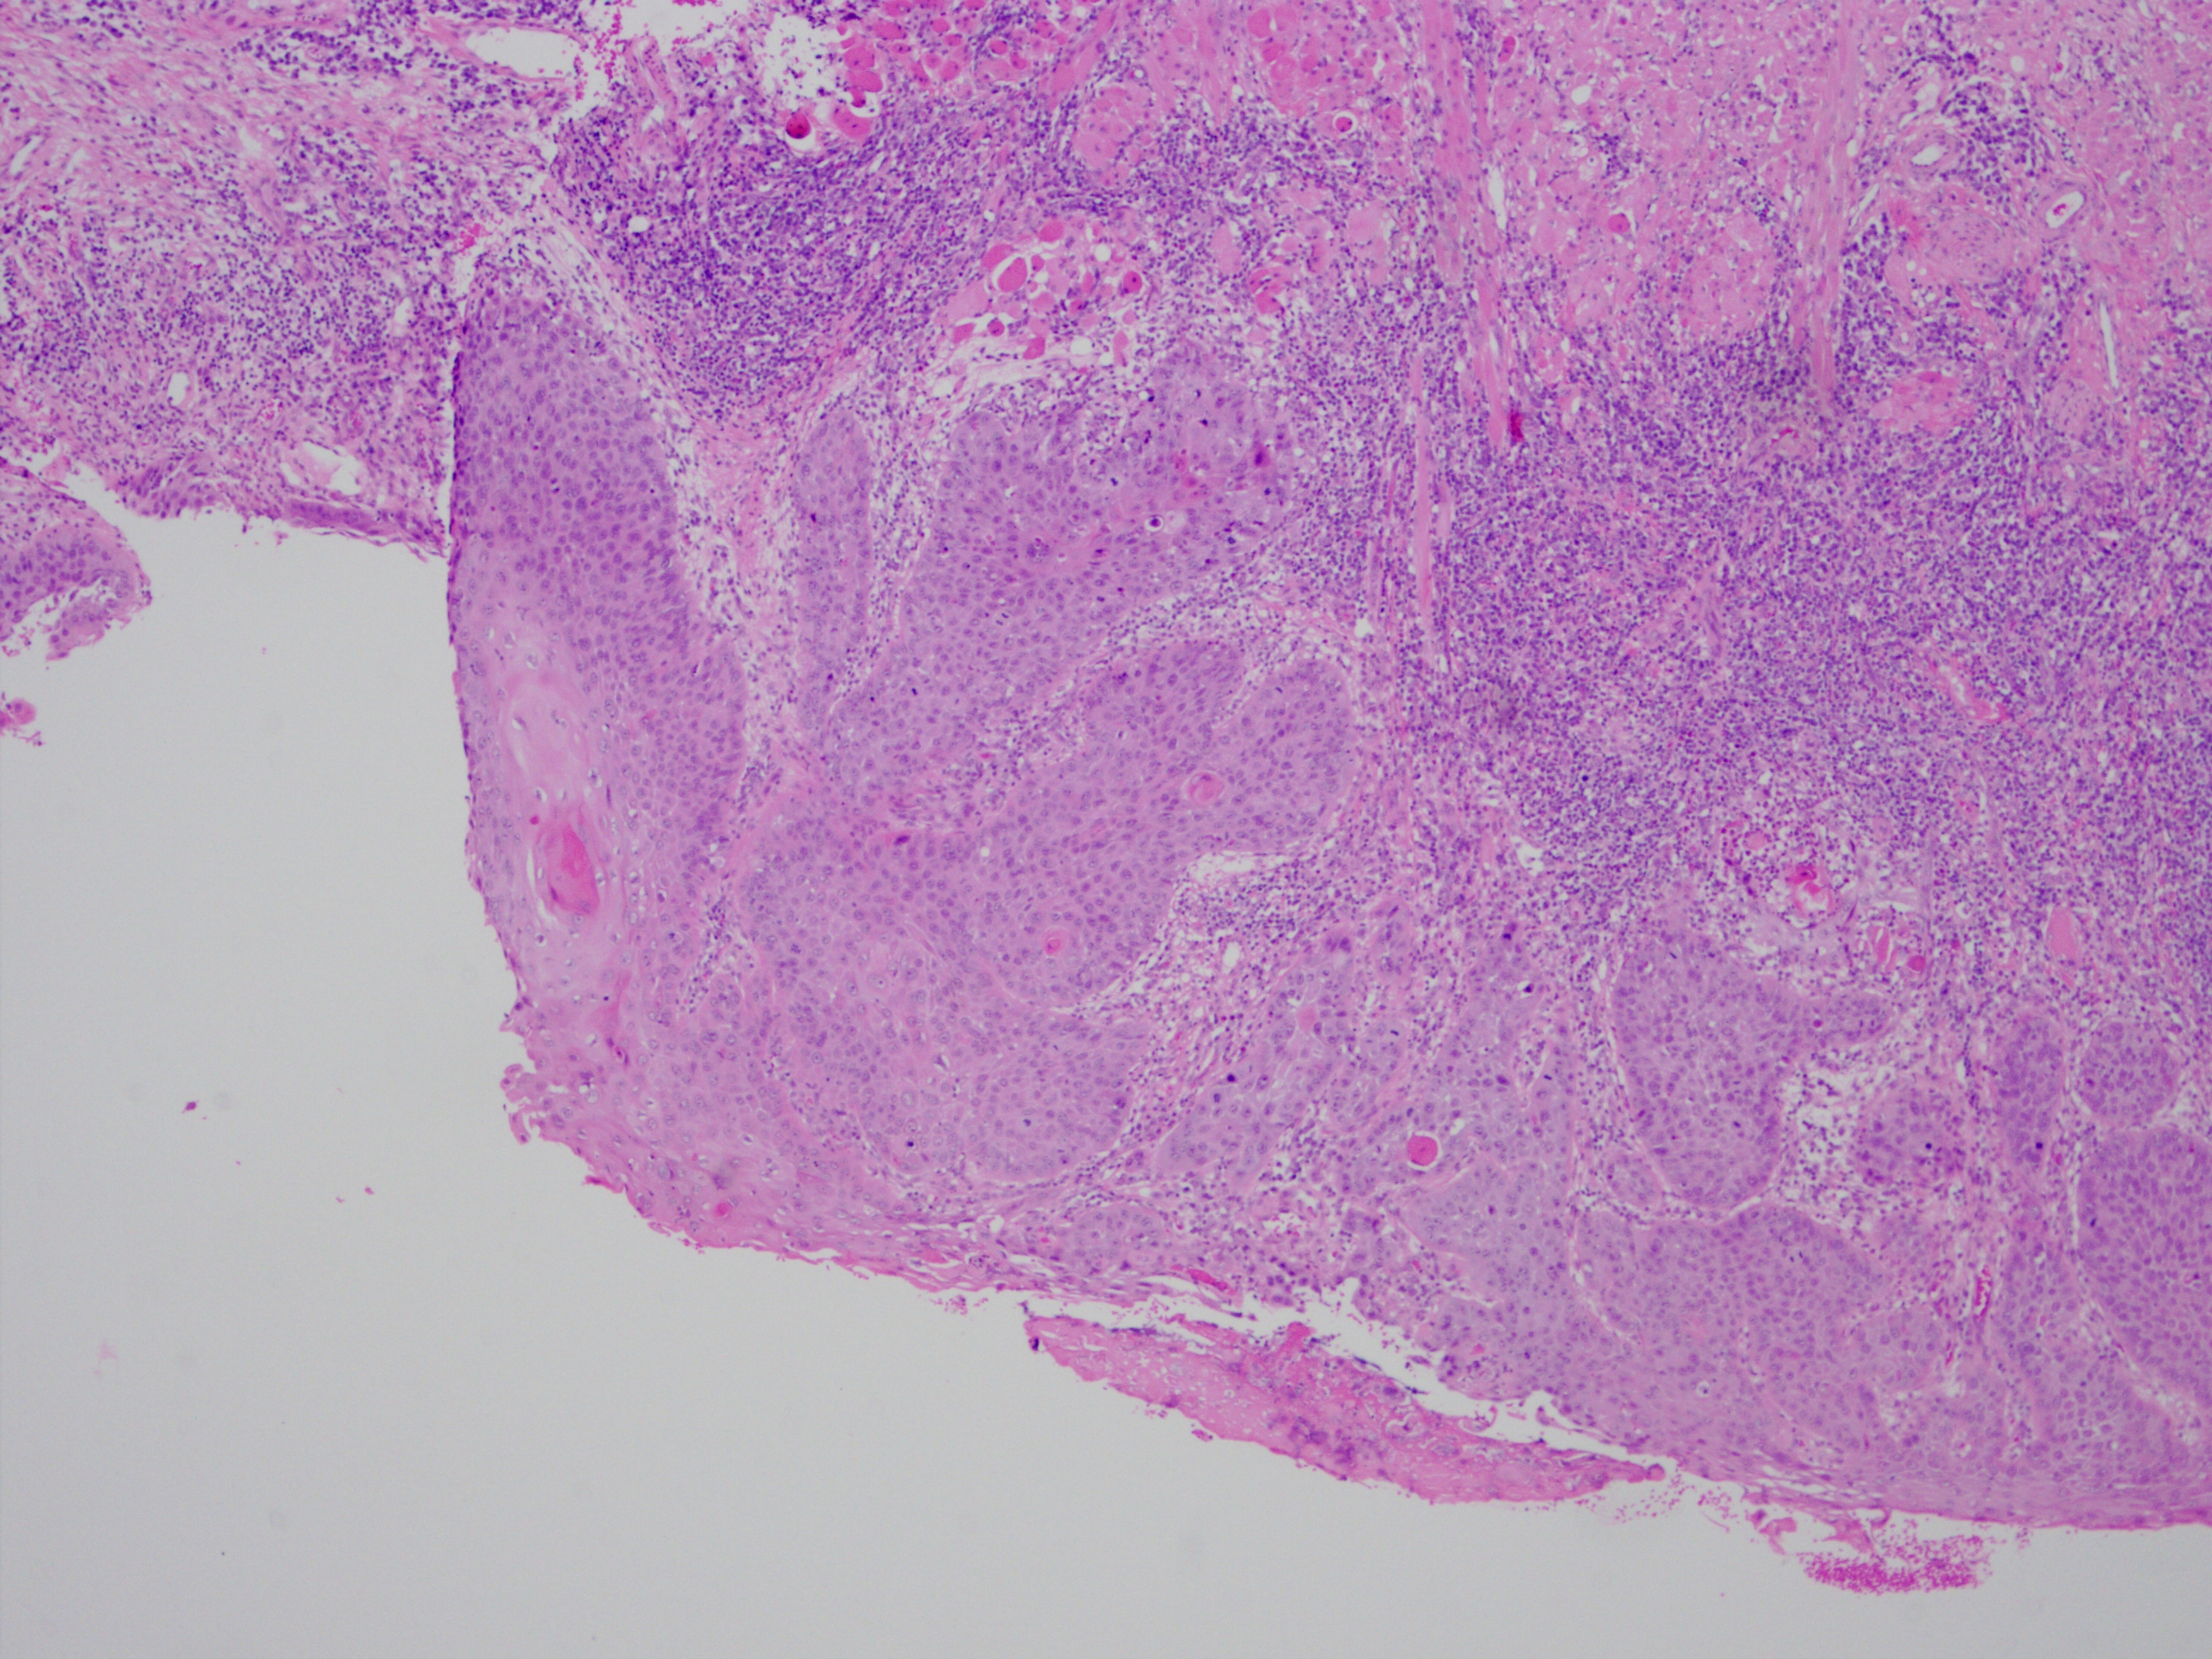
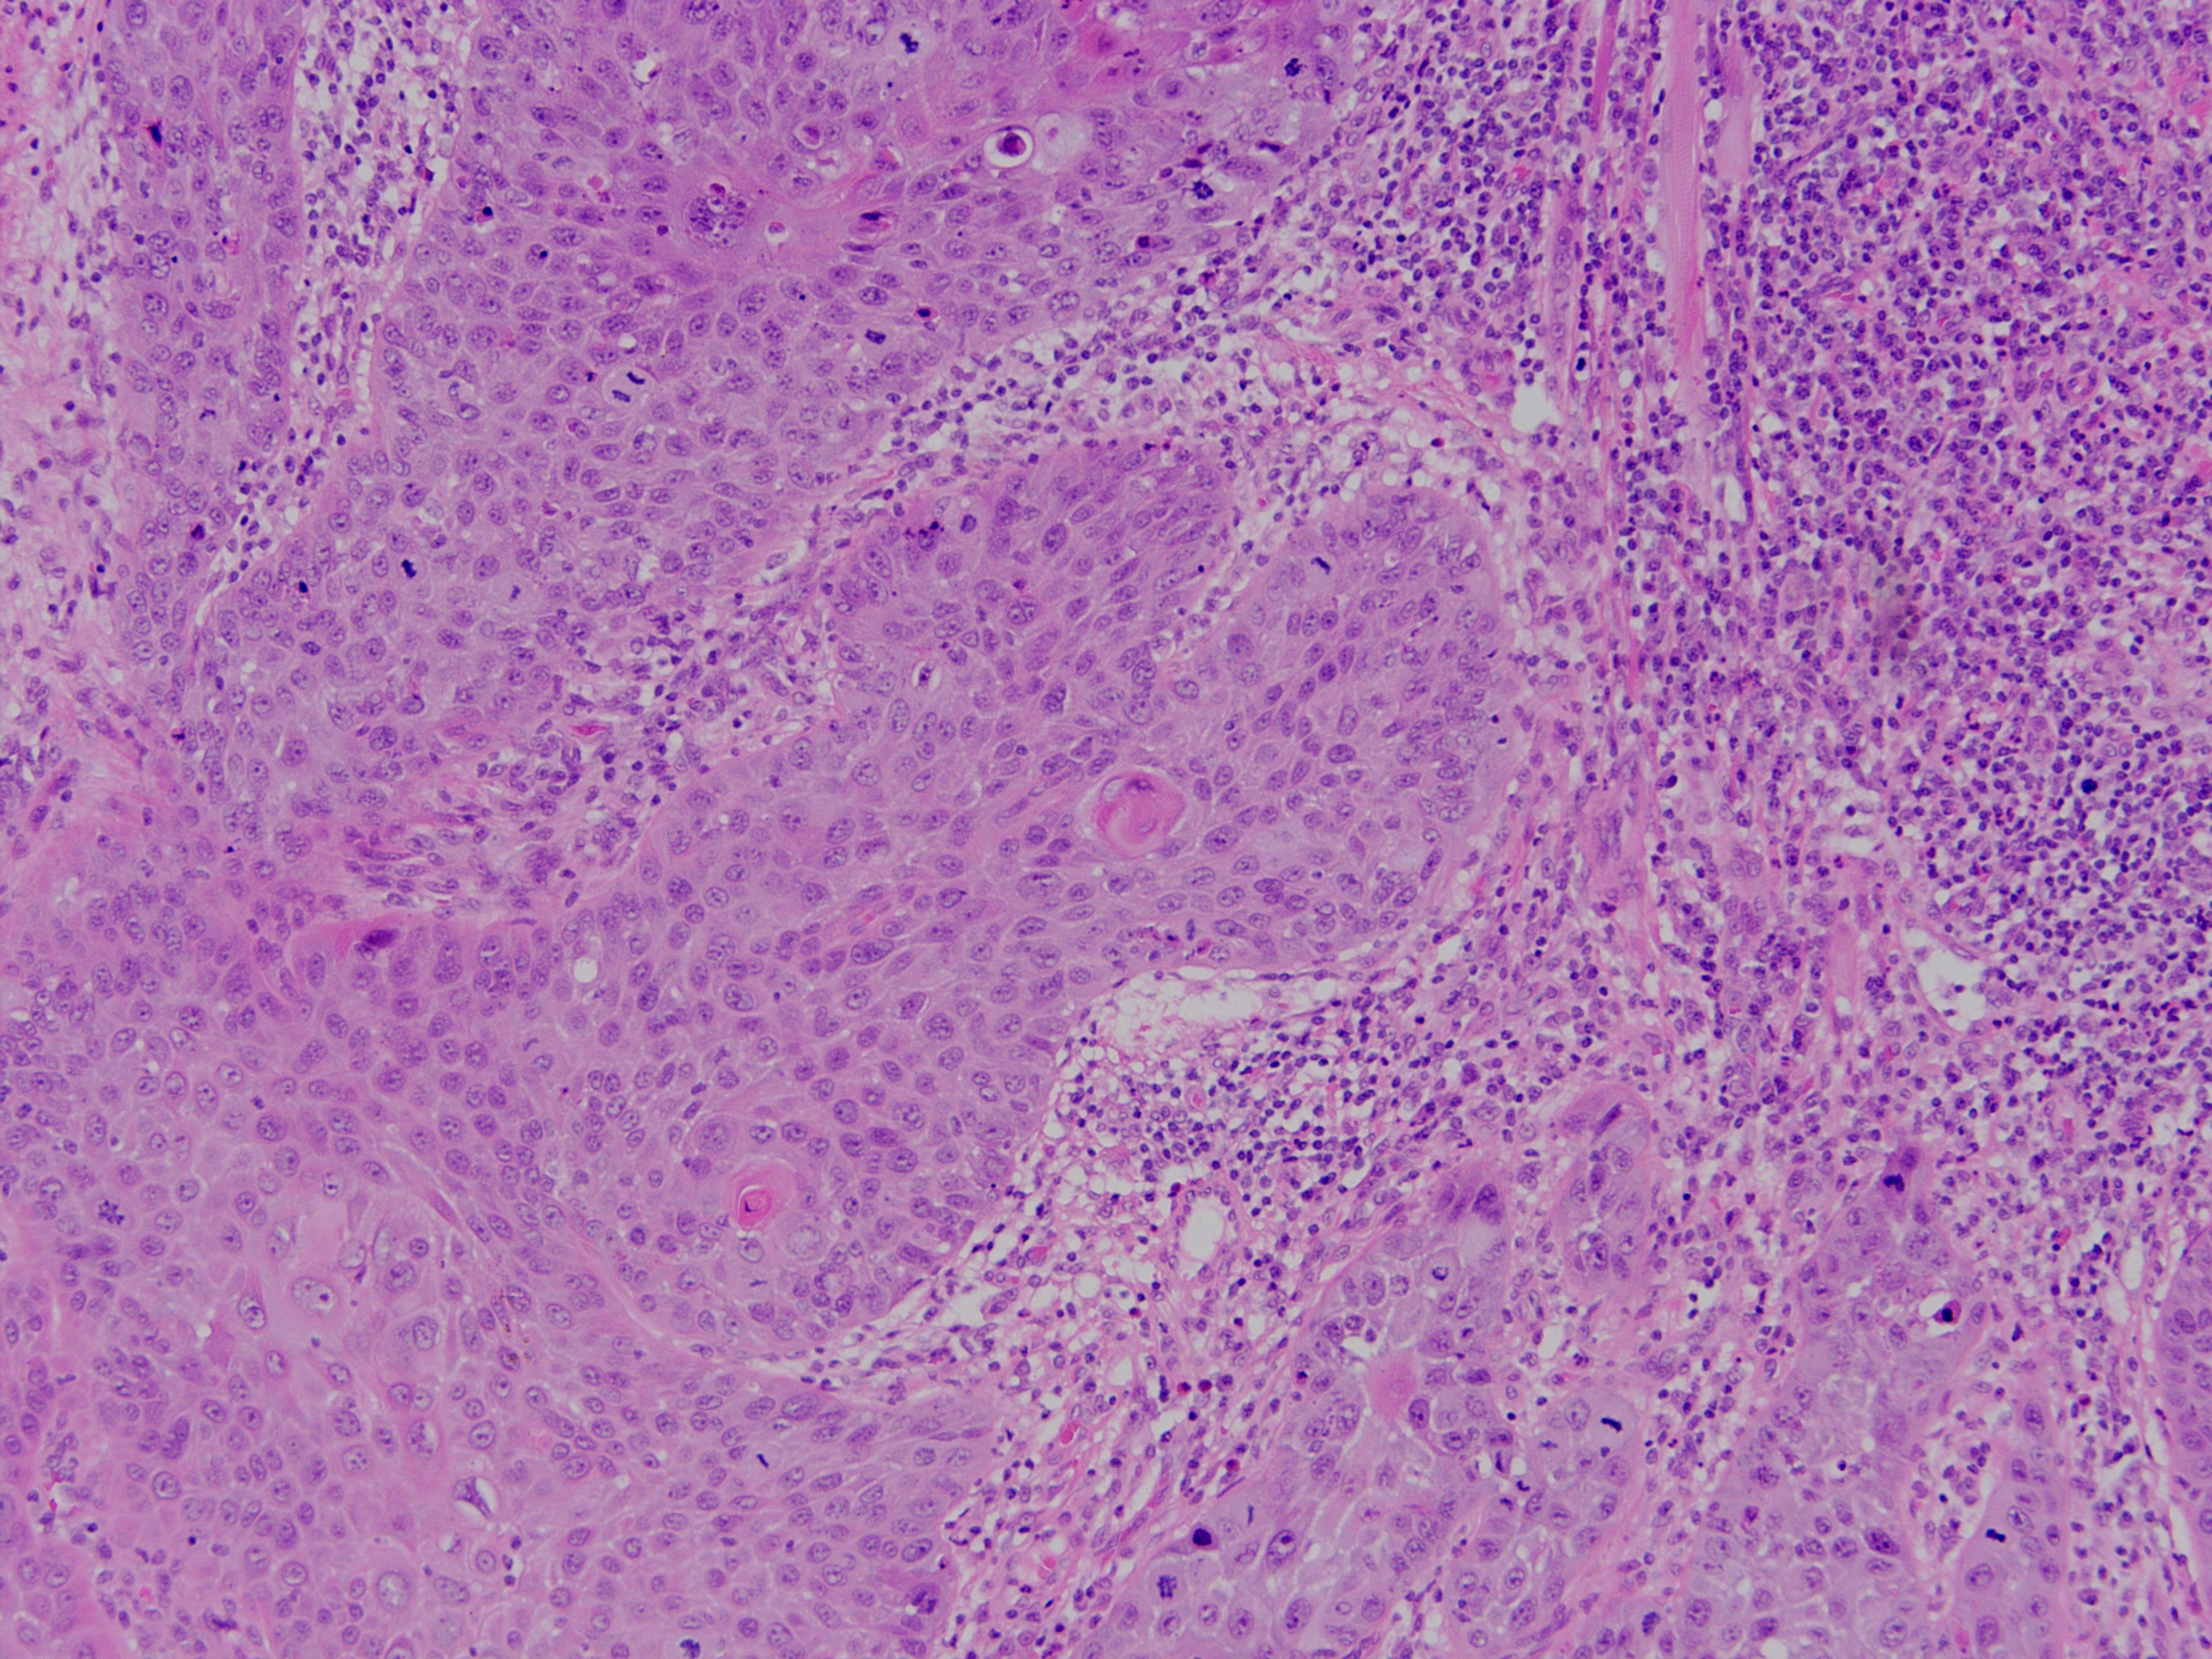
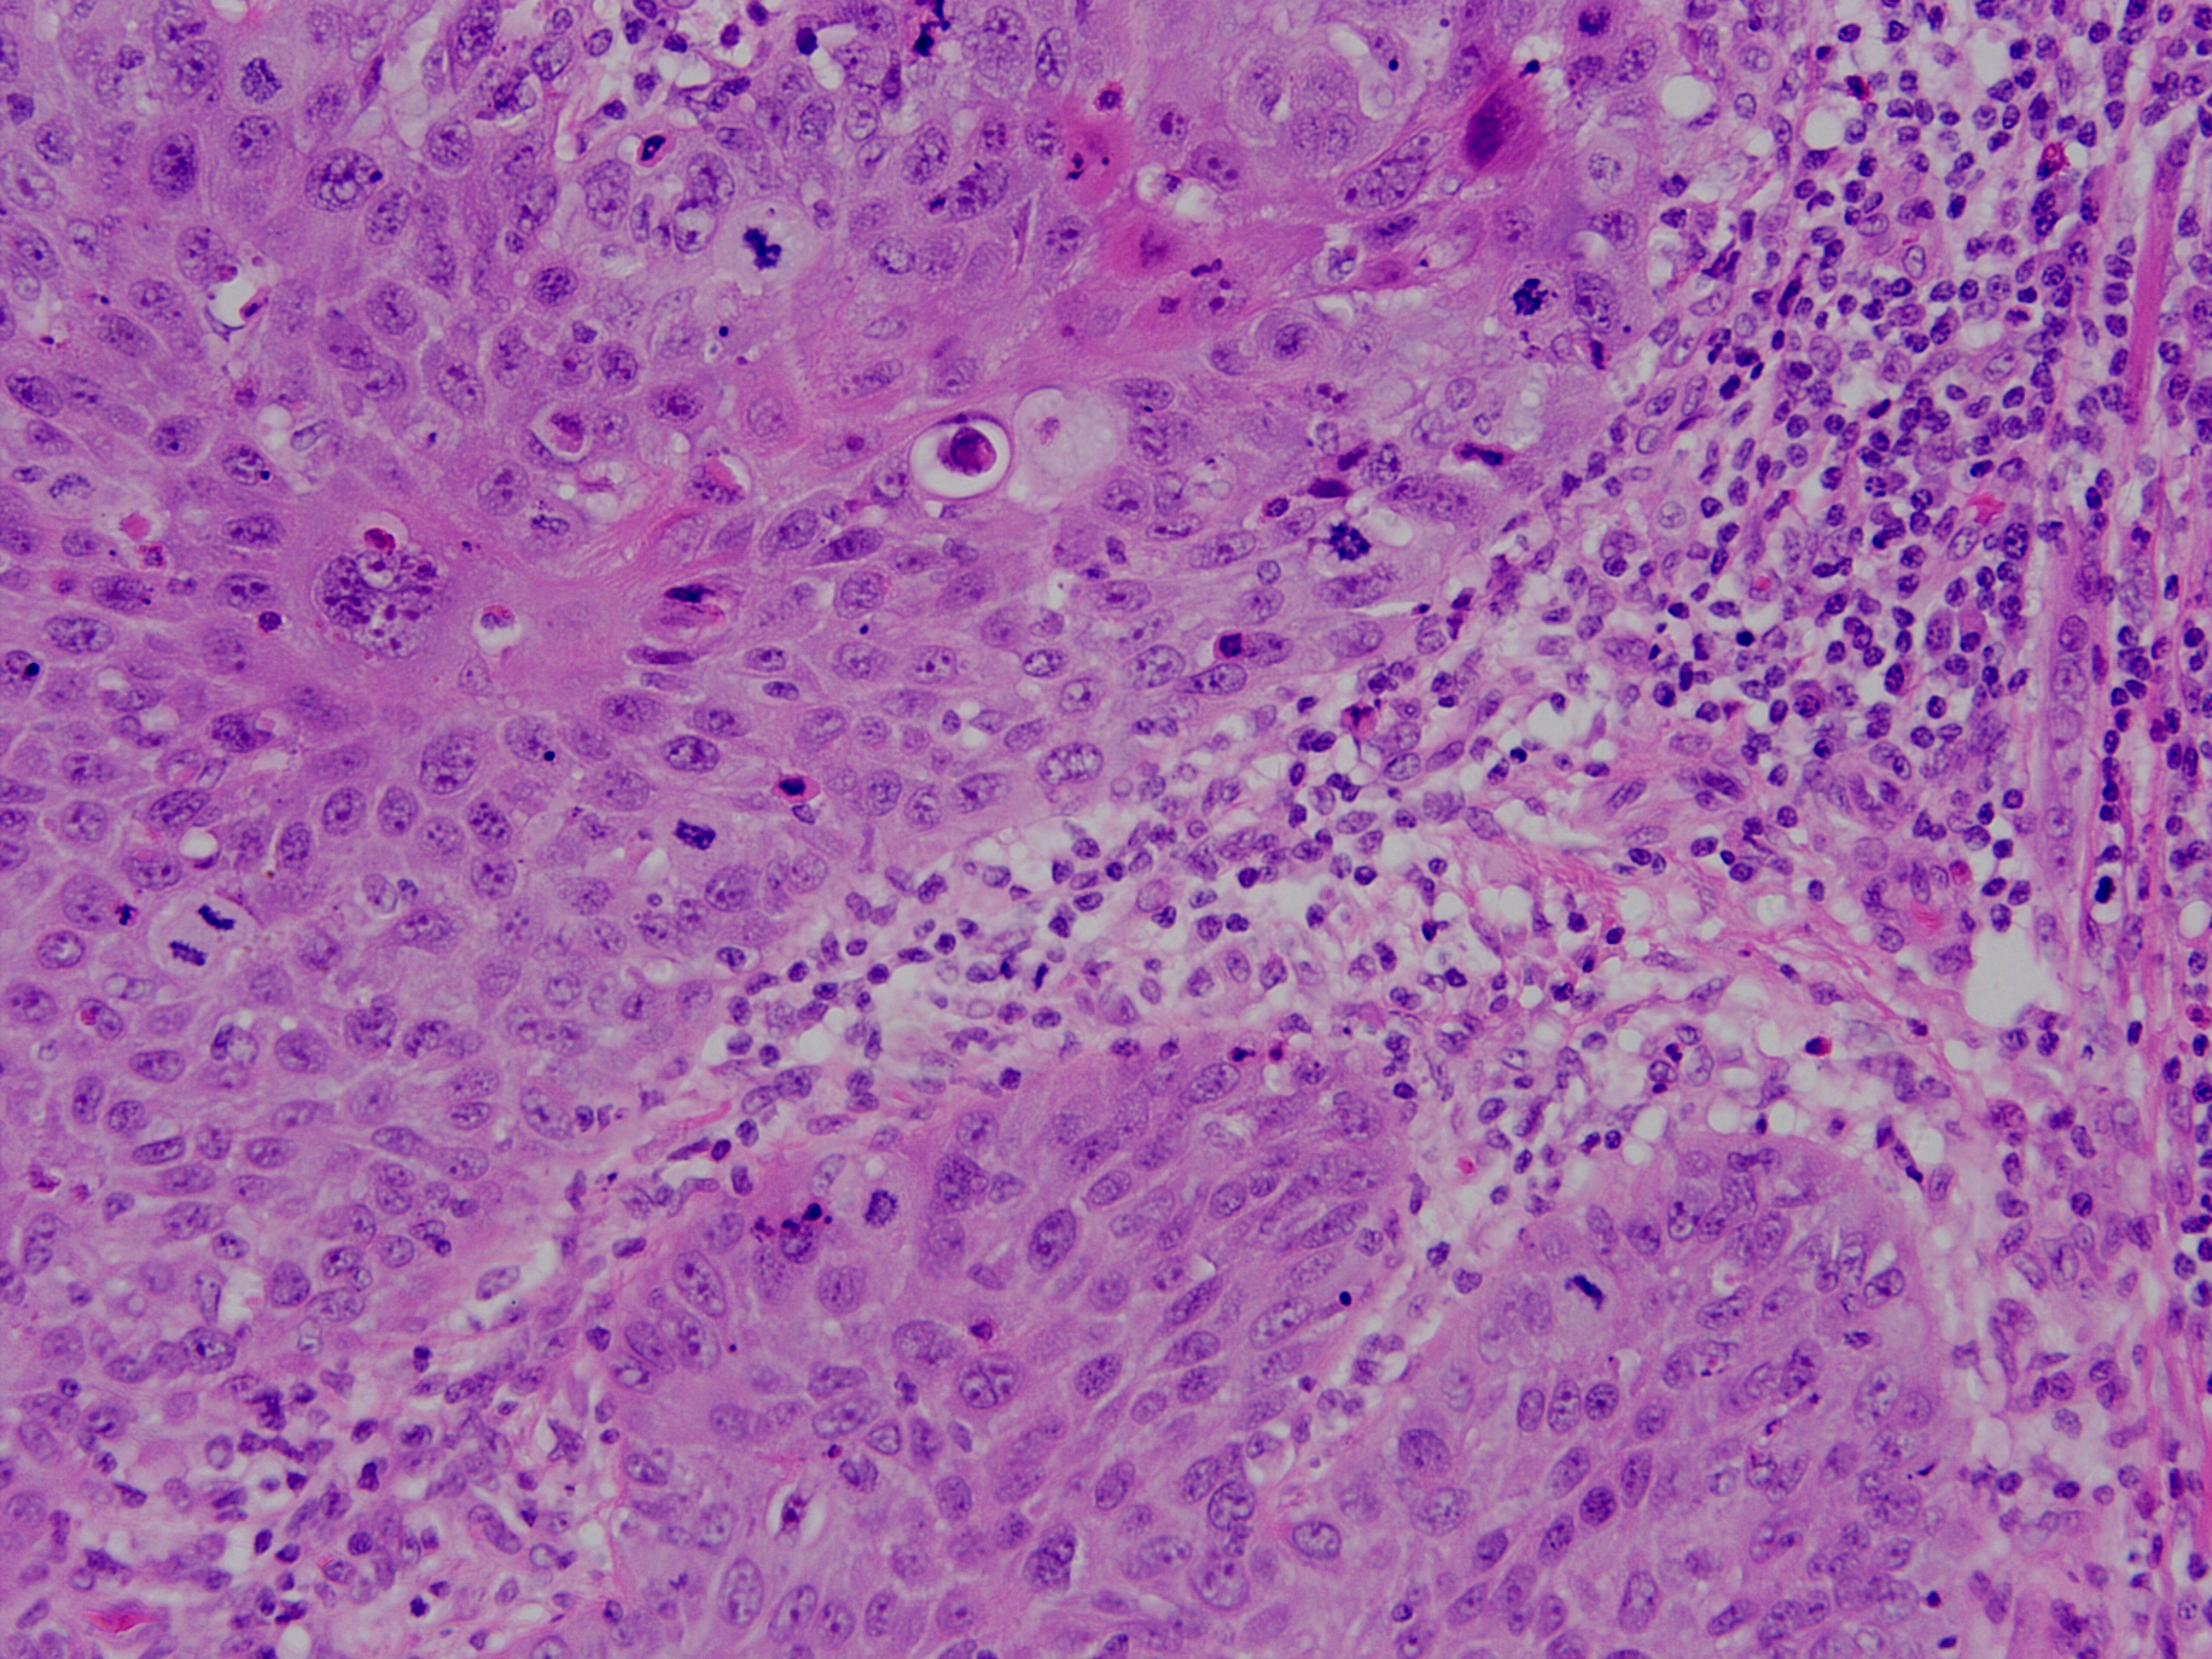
Formalin-fixed, paraffin-embedded tissue from the tongue, stained with H&E; three microscope photos from the lesion with objectives of 4×, 10× and 20×, in that order.
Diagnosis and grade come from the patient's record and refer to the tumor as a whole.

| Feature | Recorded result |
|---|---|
| Diagnosis | squamous cell carcinoma |
| Histologic grade | moderately differentiated |